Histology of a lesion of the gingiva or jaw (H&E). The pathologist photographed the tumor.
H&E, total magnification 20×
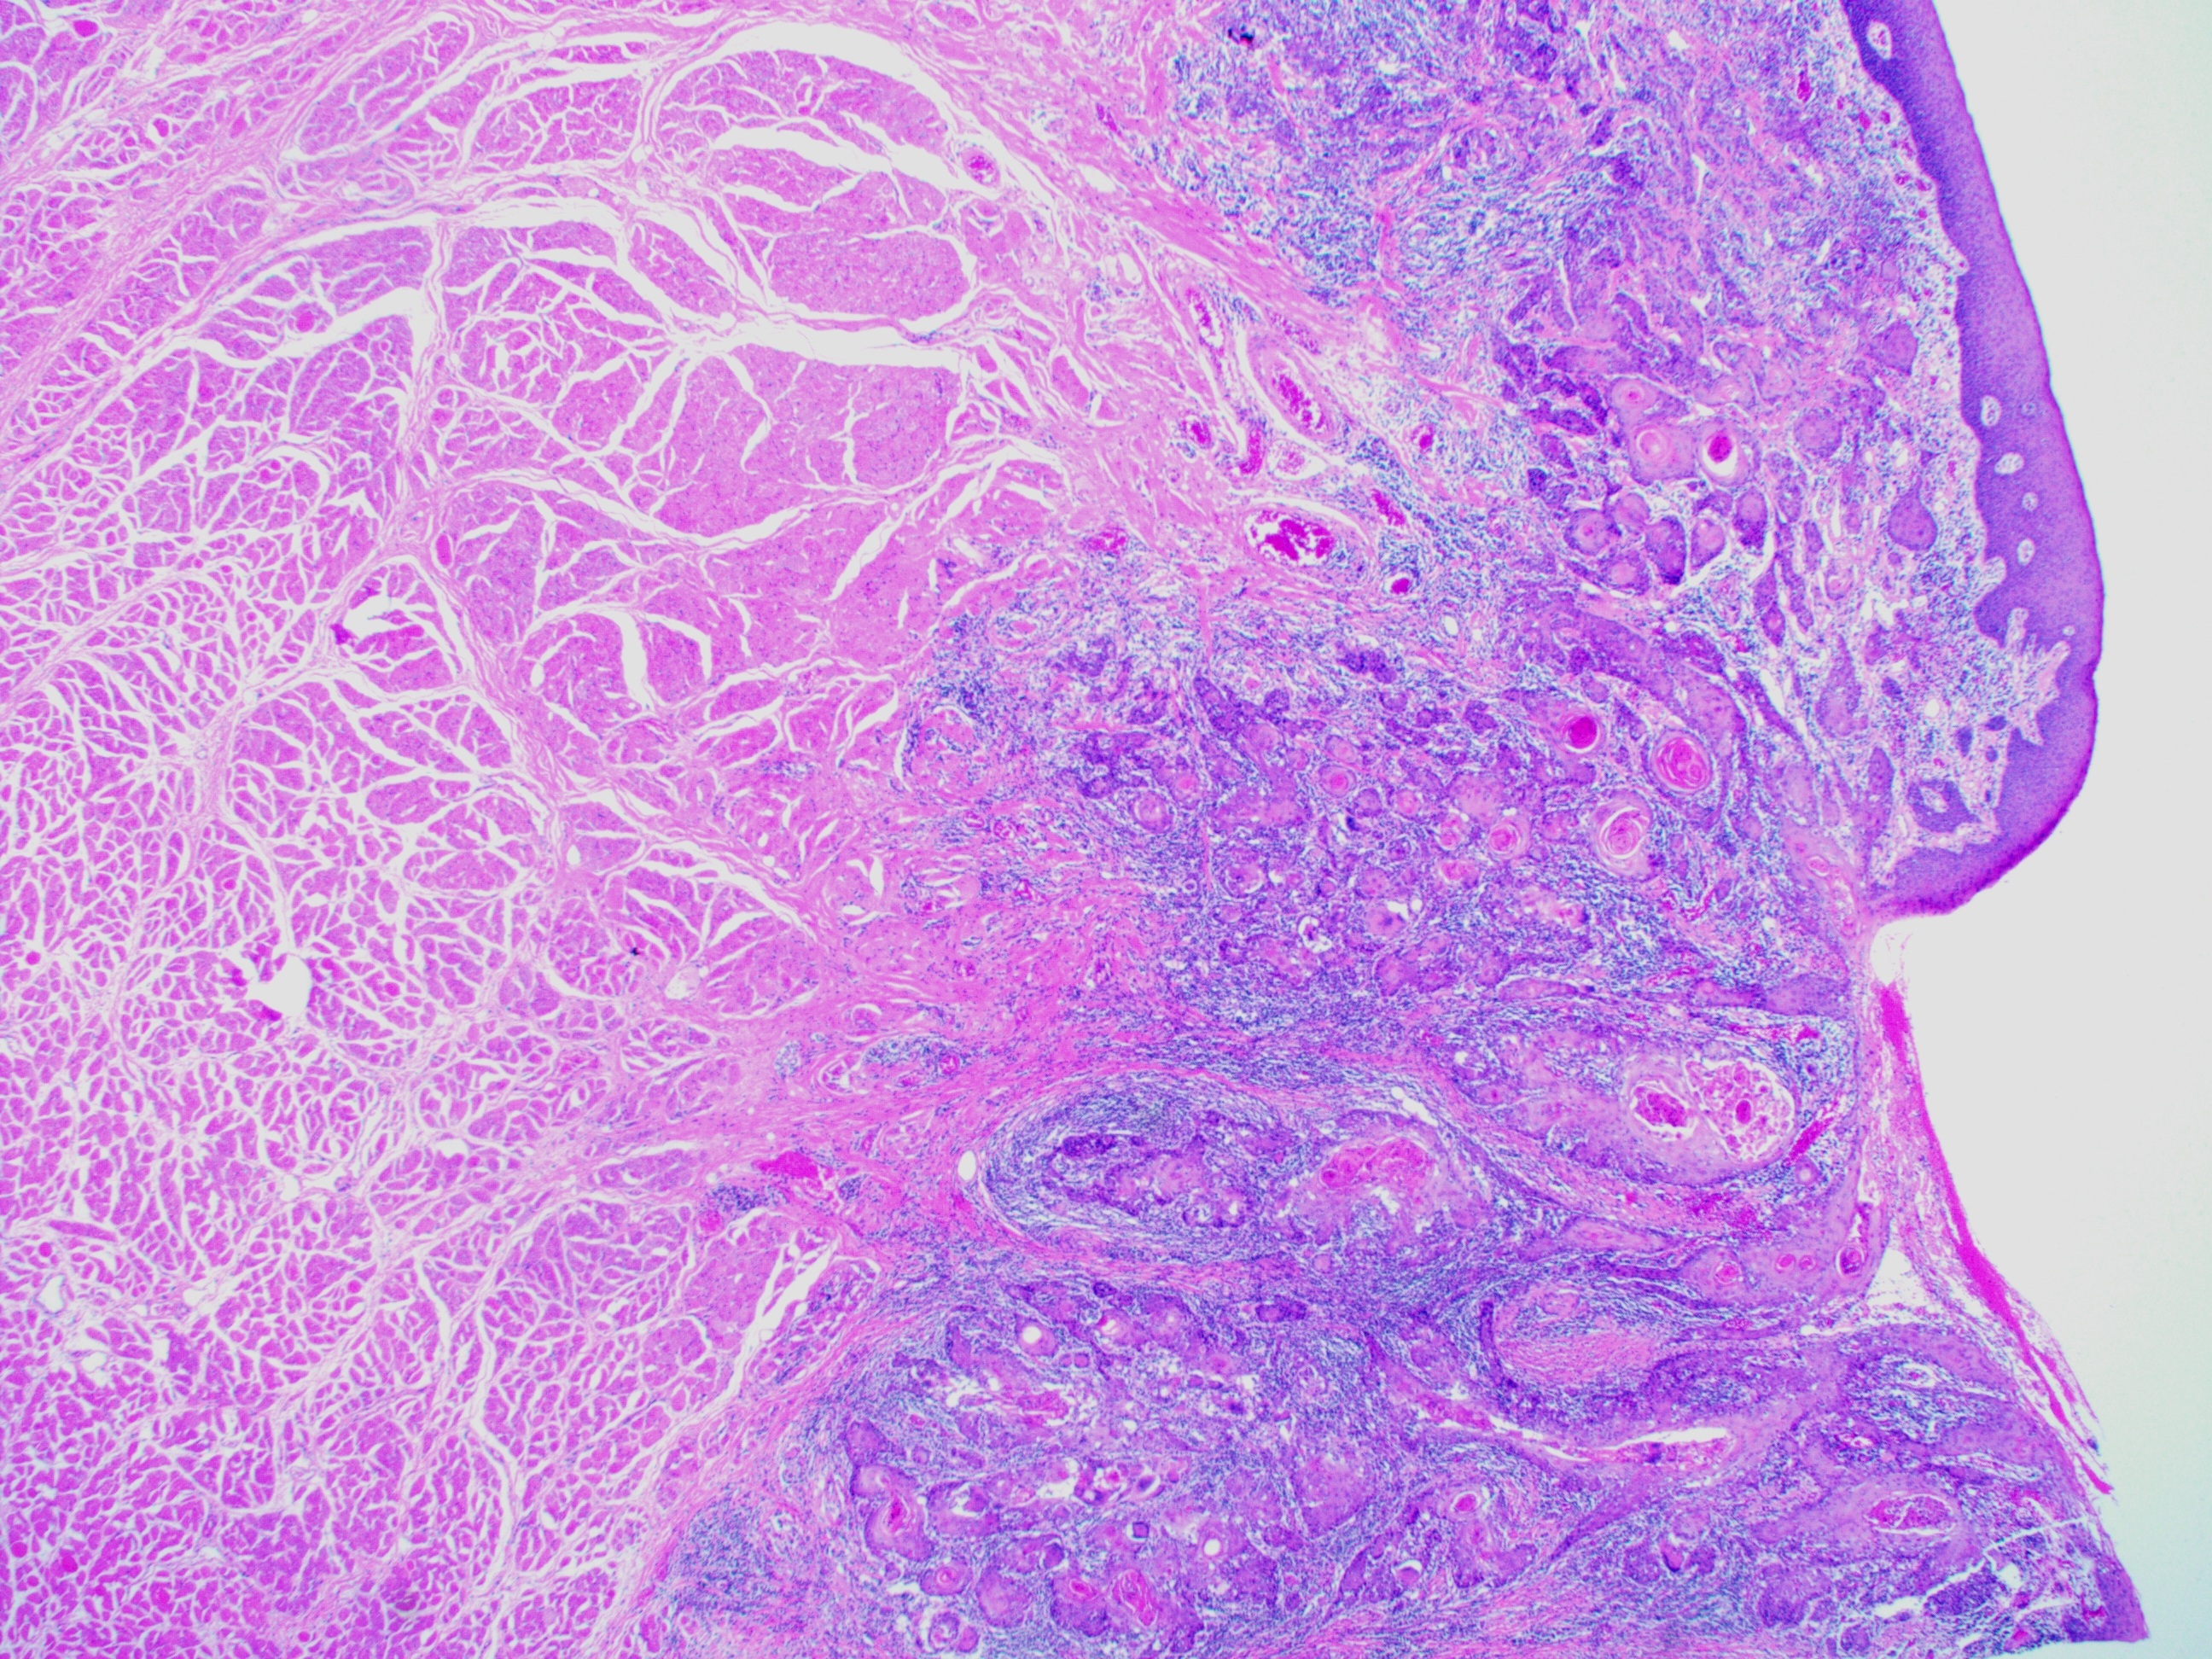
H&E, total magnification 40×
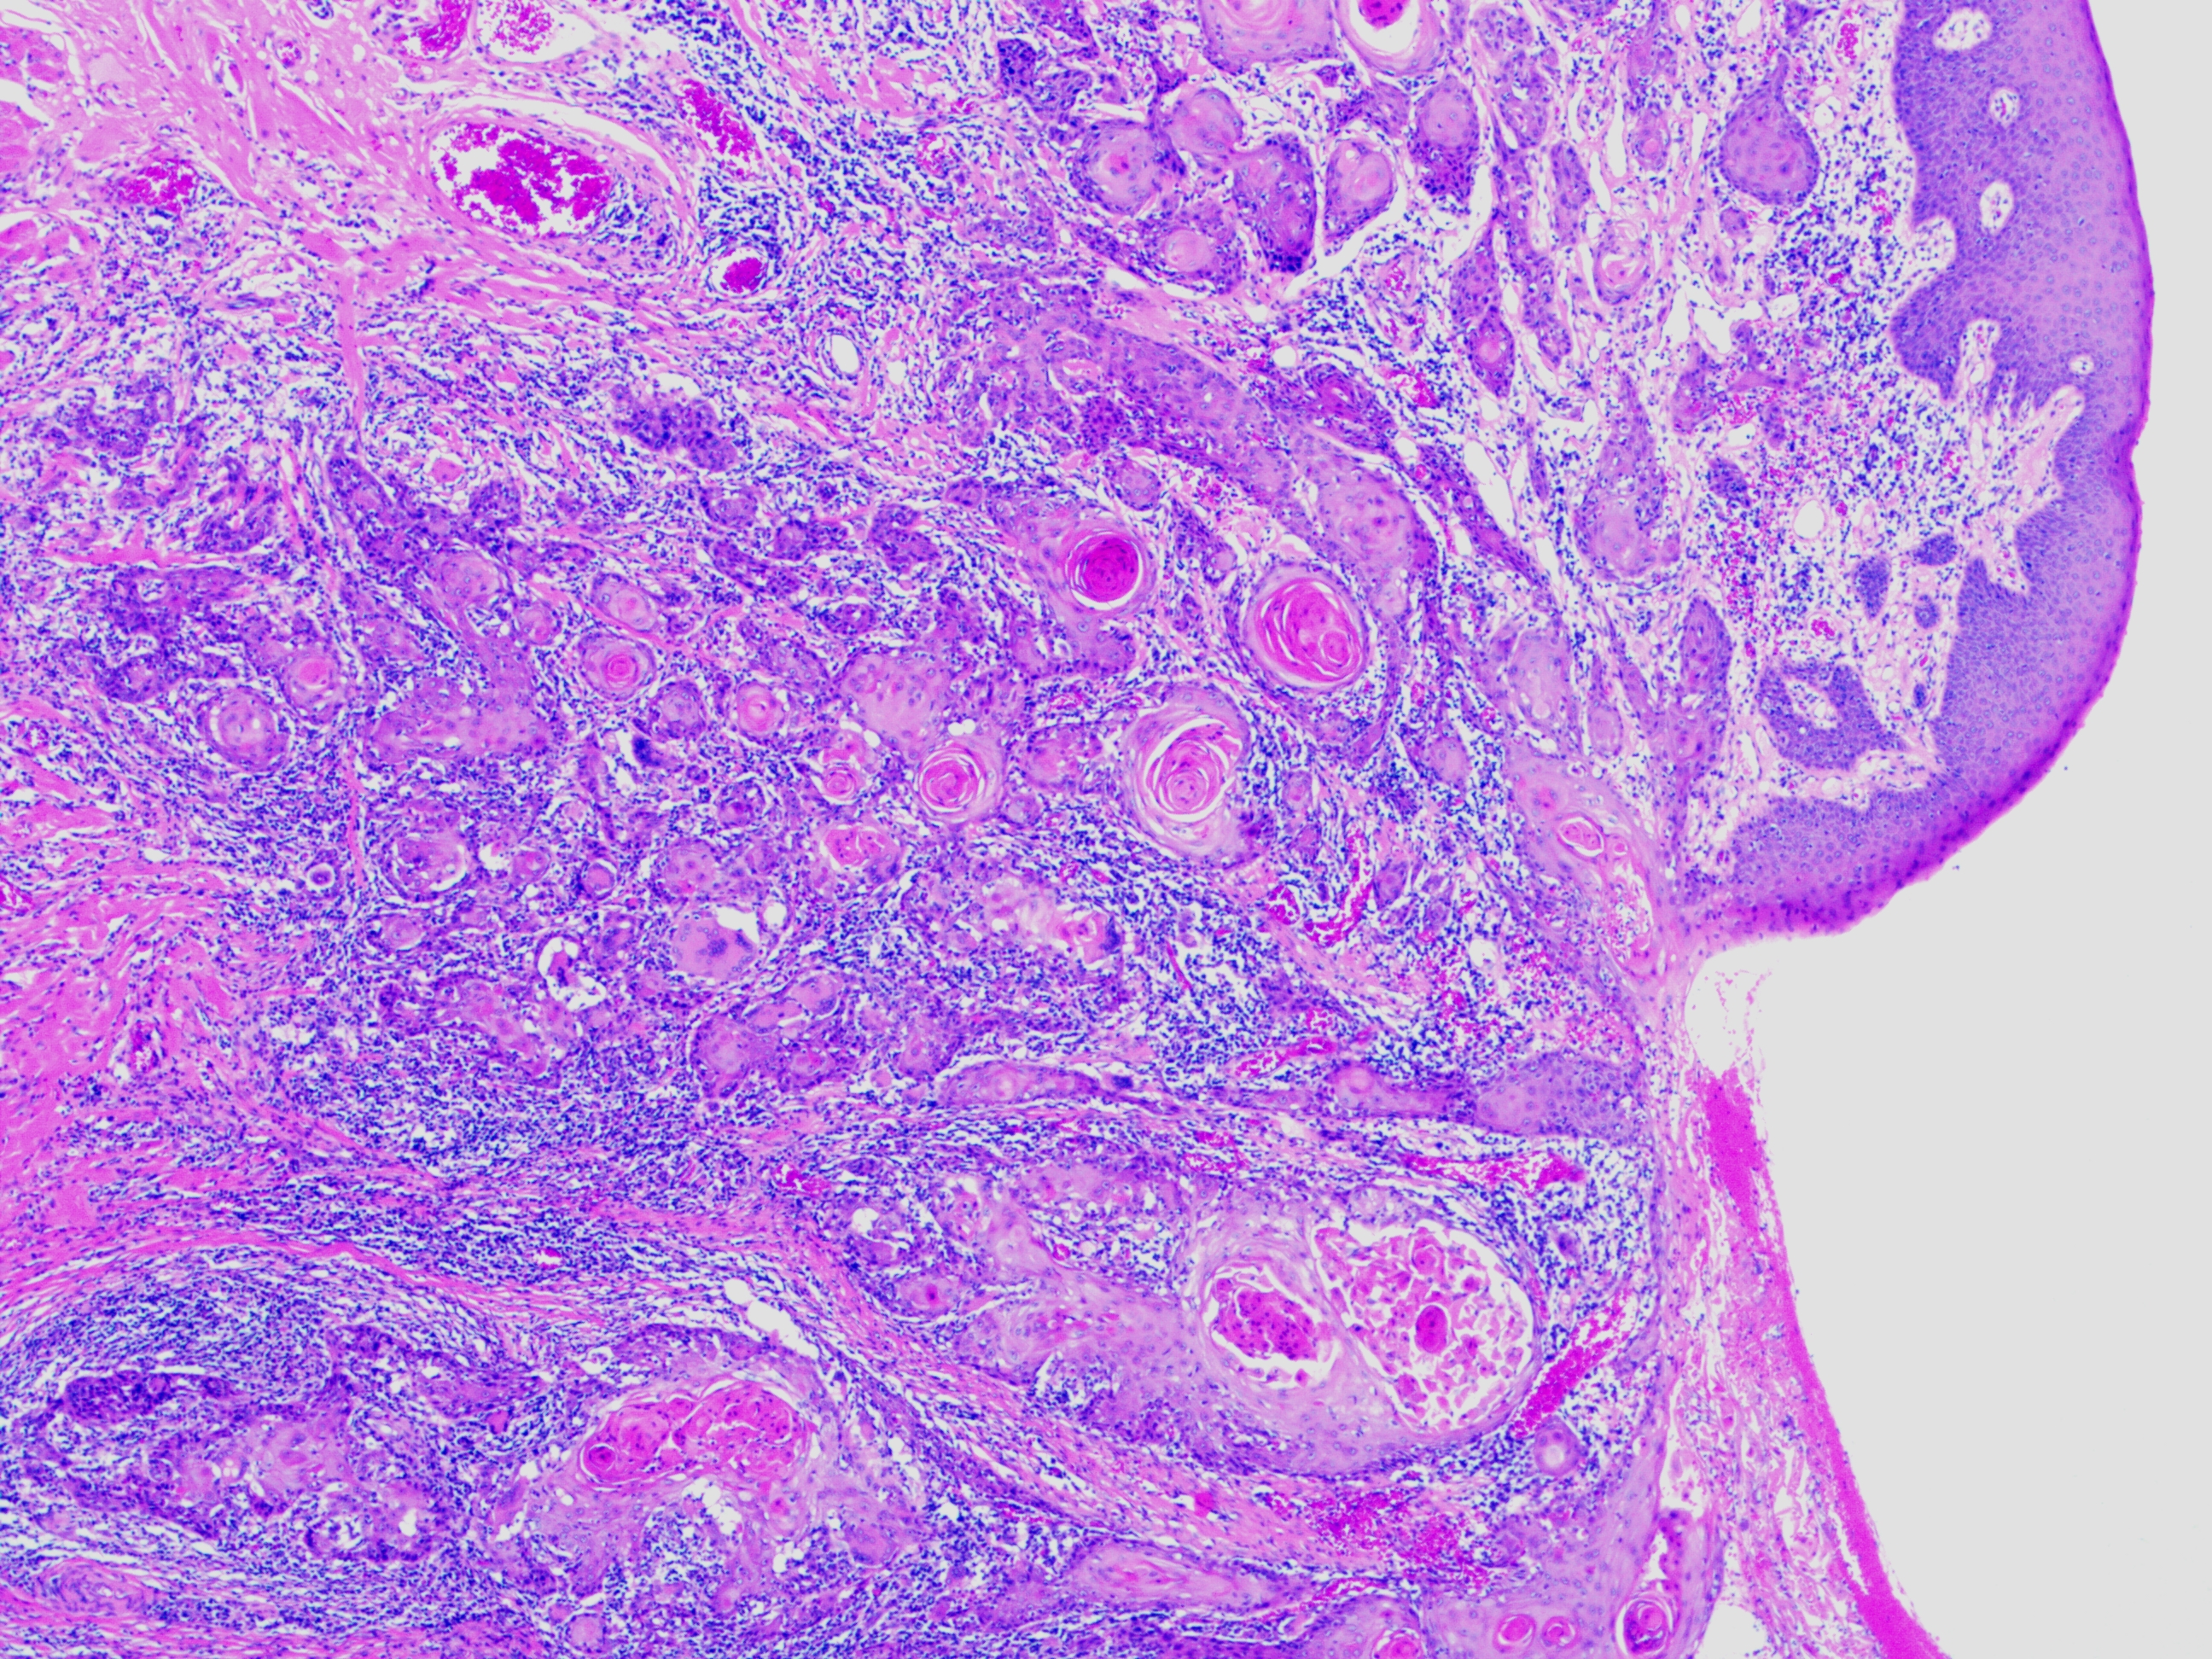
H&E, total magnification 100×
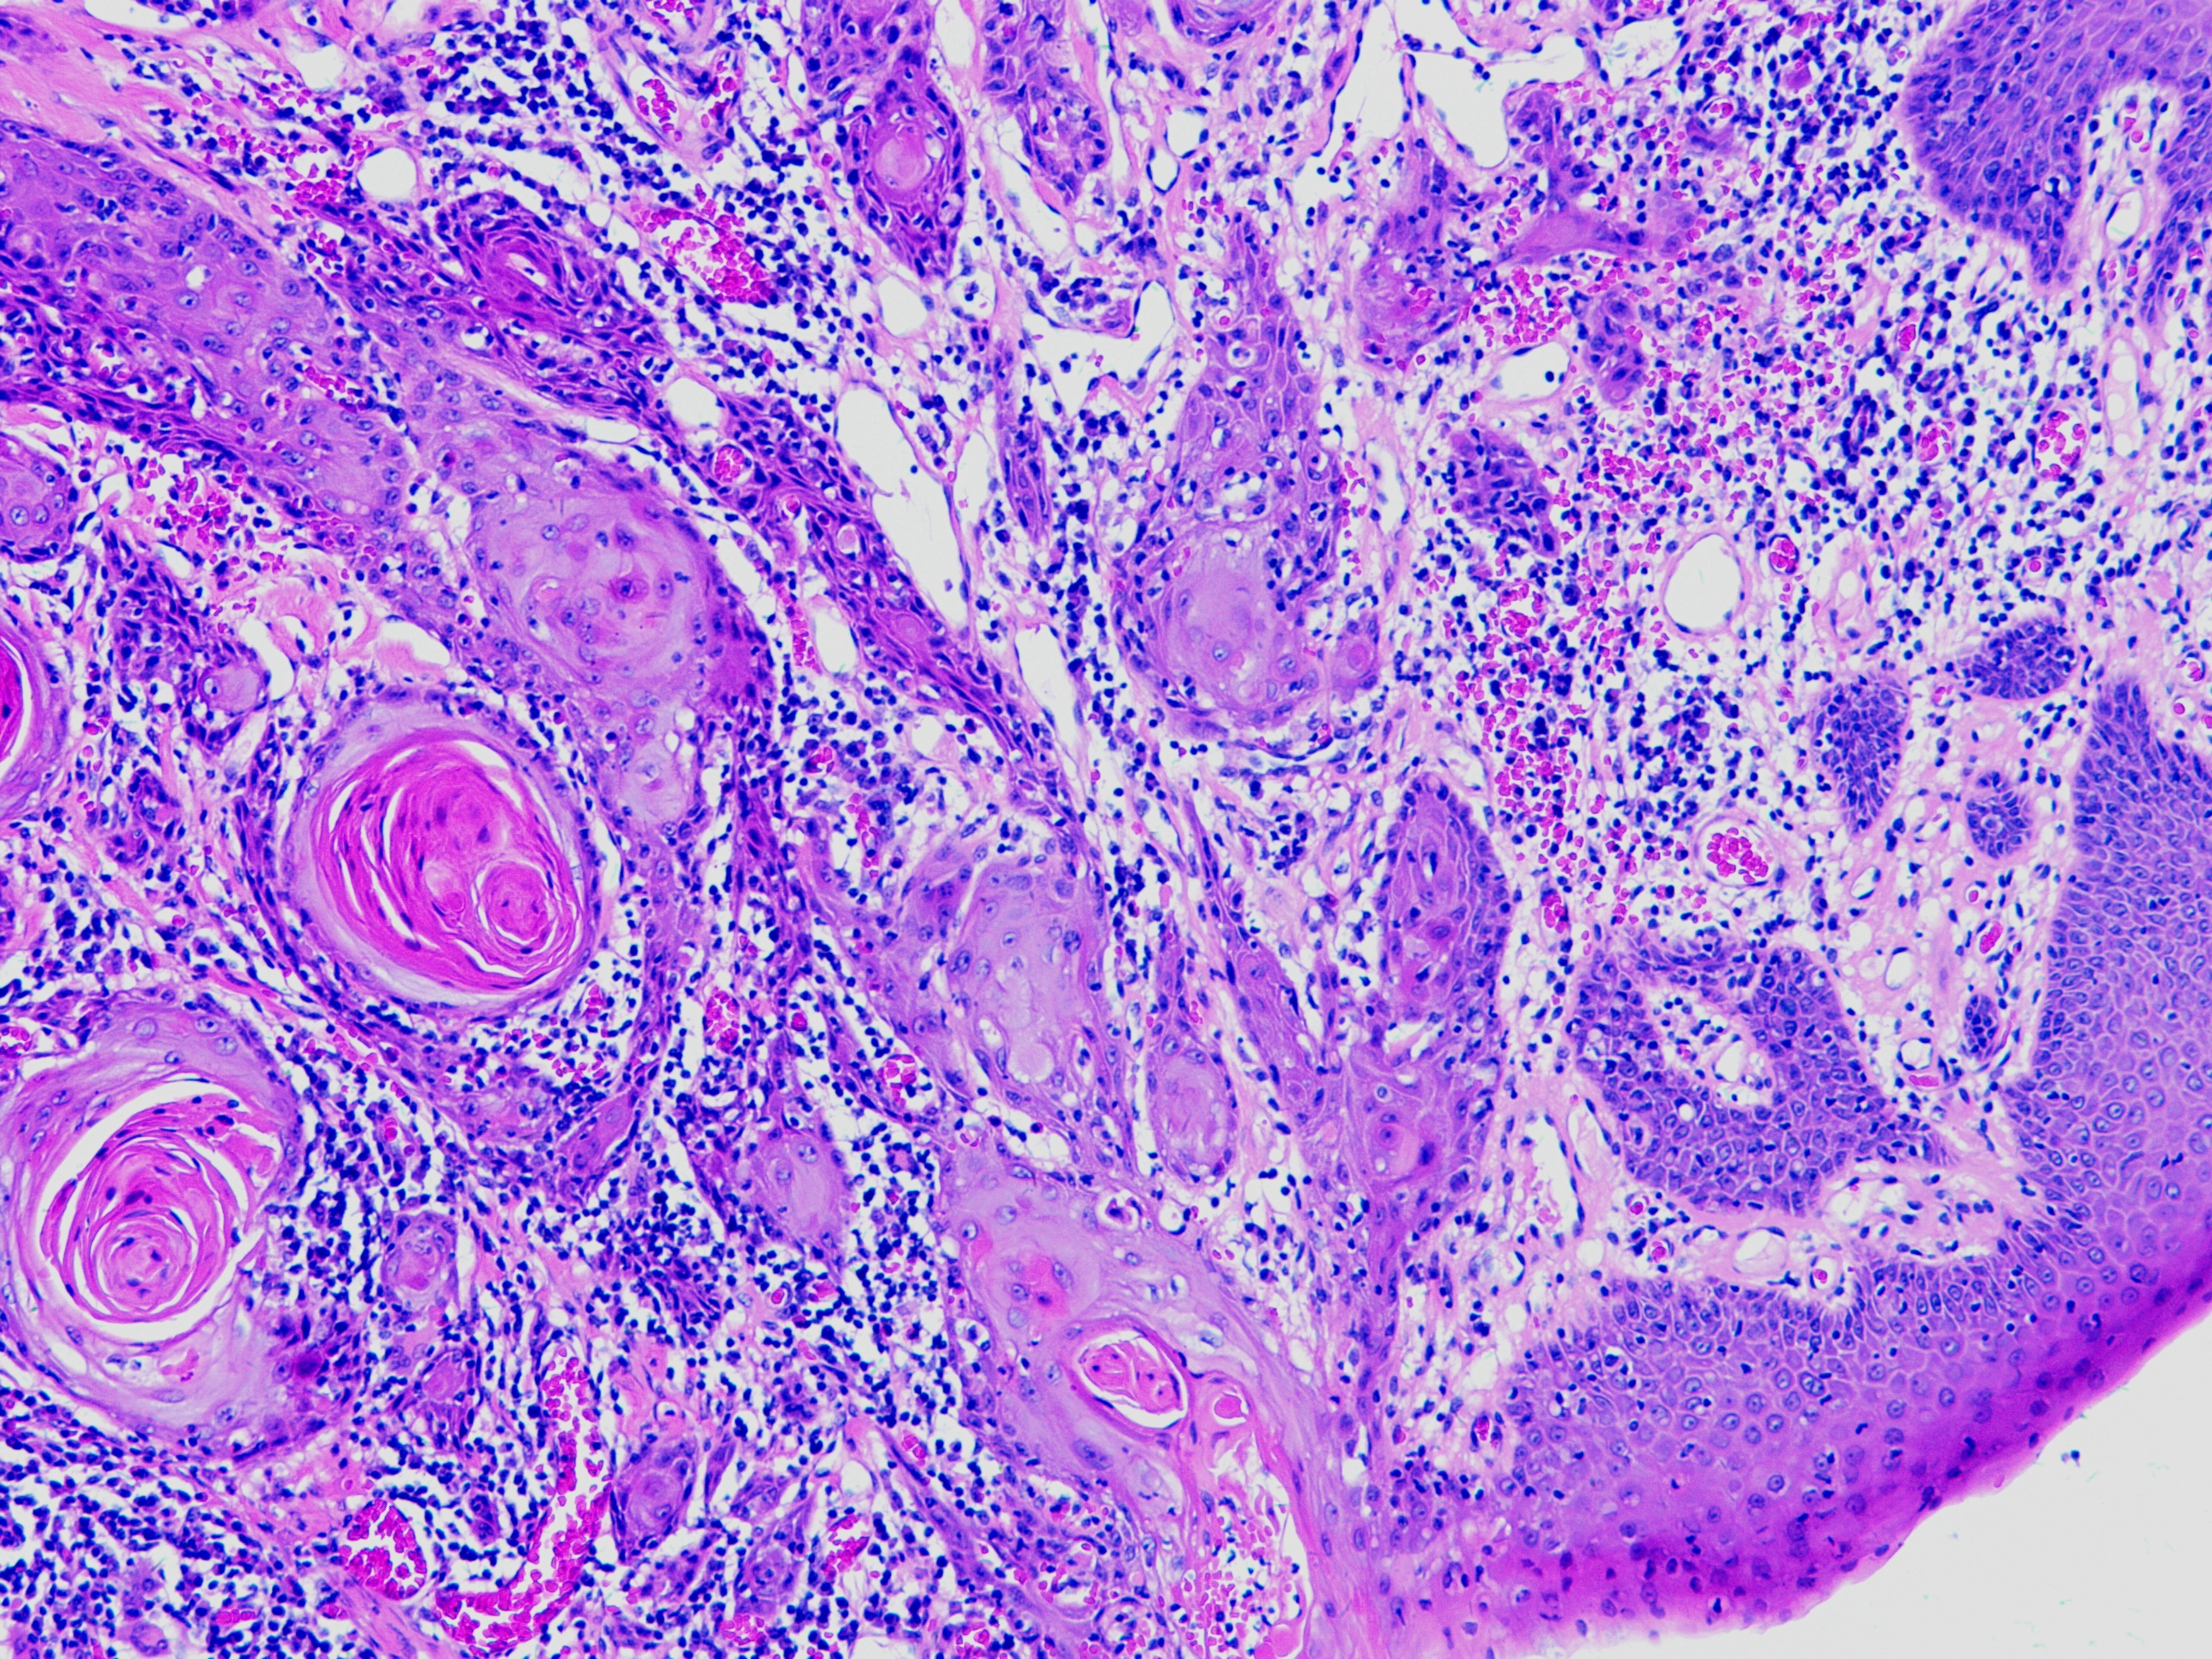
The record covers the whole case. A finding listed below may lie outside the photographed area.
The patient's tumor was reported as well differentiated squamous cell carcinoma of the gingiva or jaw. The record shows no intravascular tumor emboli, perineural invasion or regional lymph node metastasis. The resection margin was recorded as clear of tumor.